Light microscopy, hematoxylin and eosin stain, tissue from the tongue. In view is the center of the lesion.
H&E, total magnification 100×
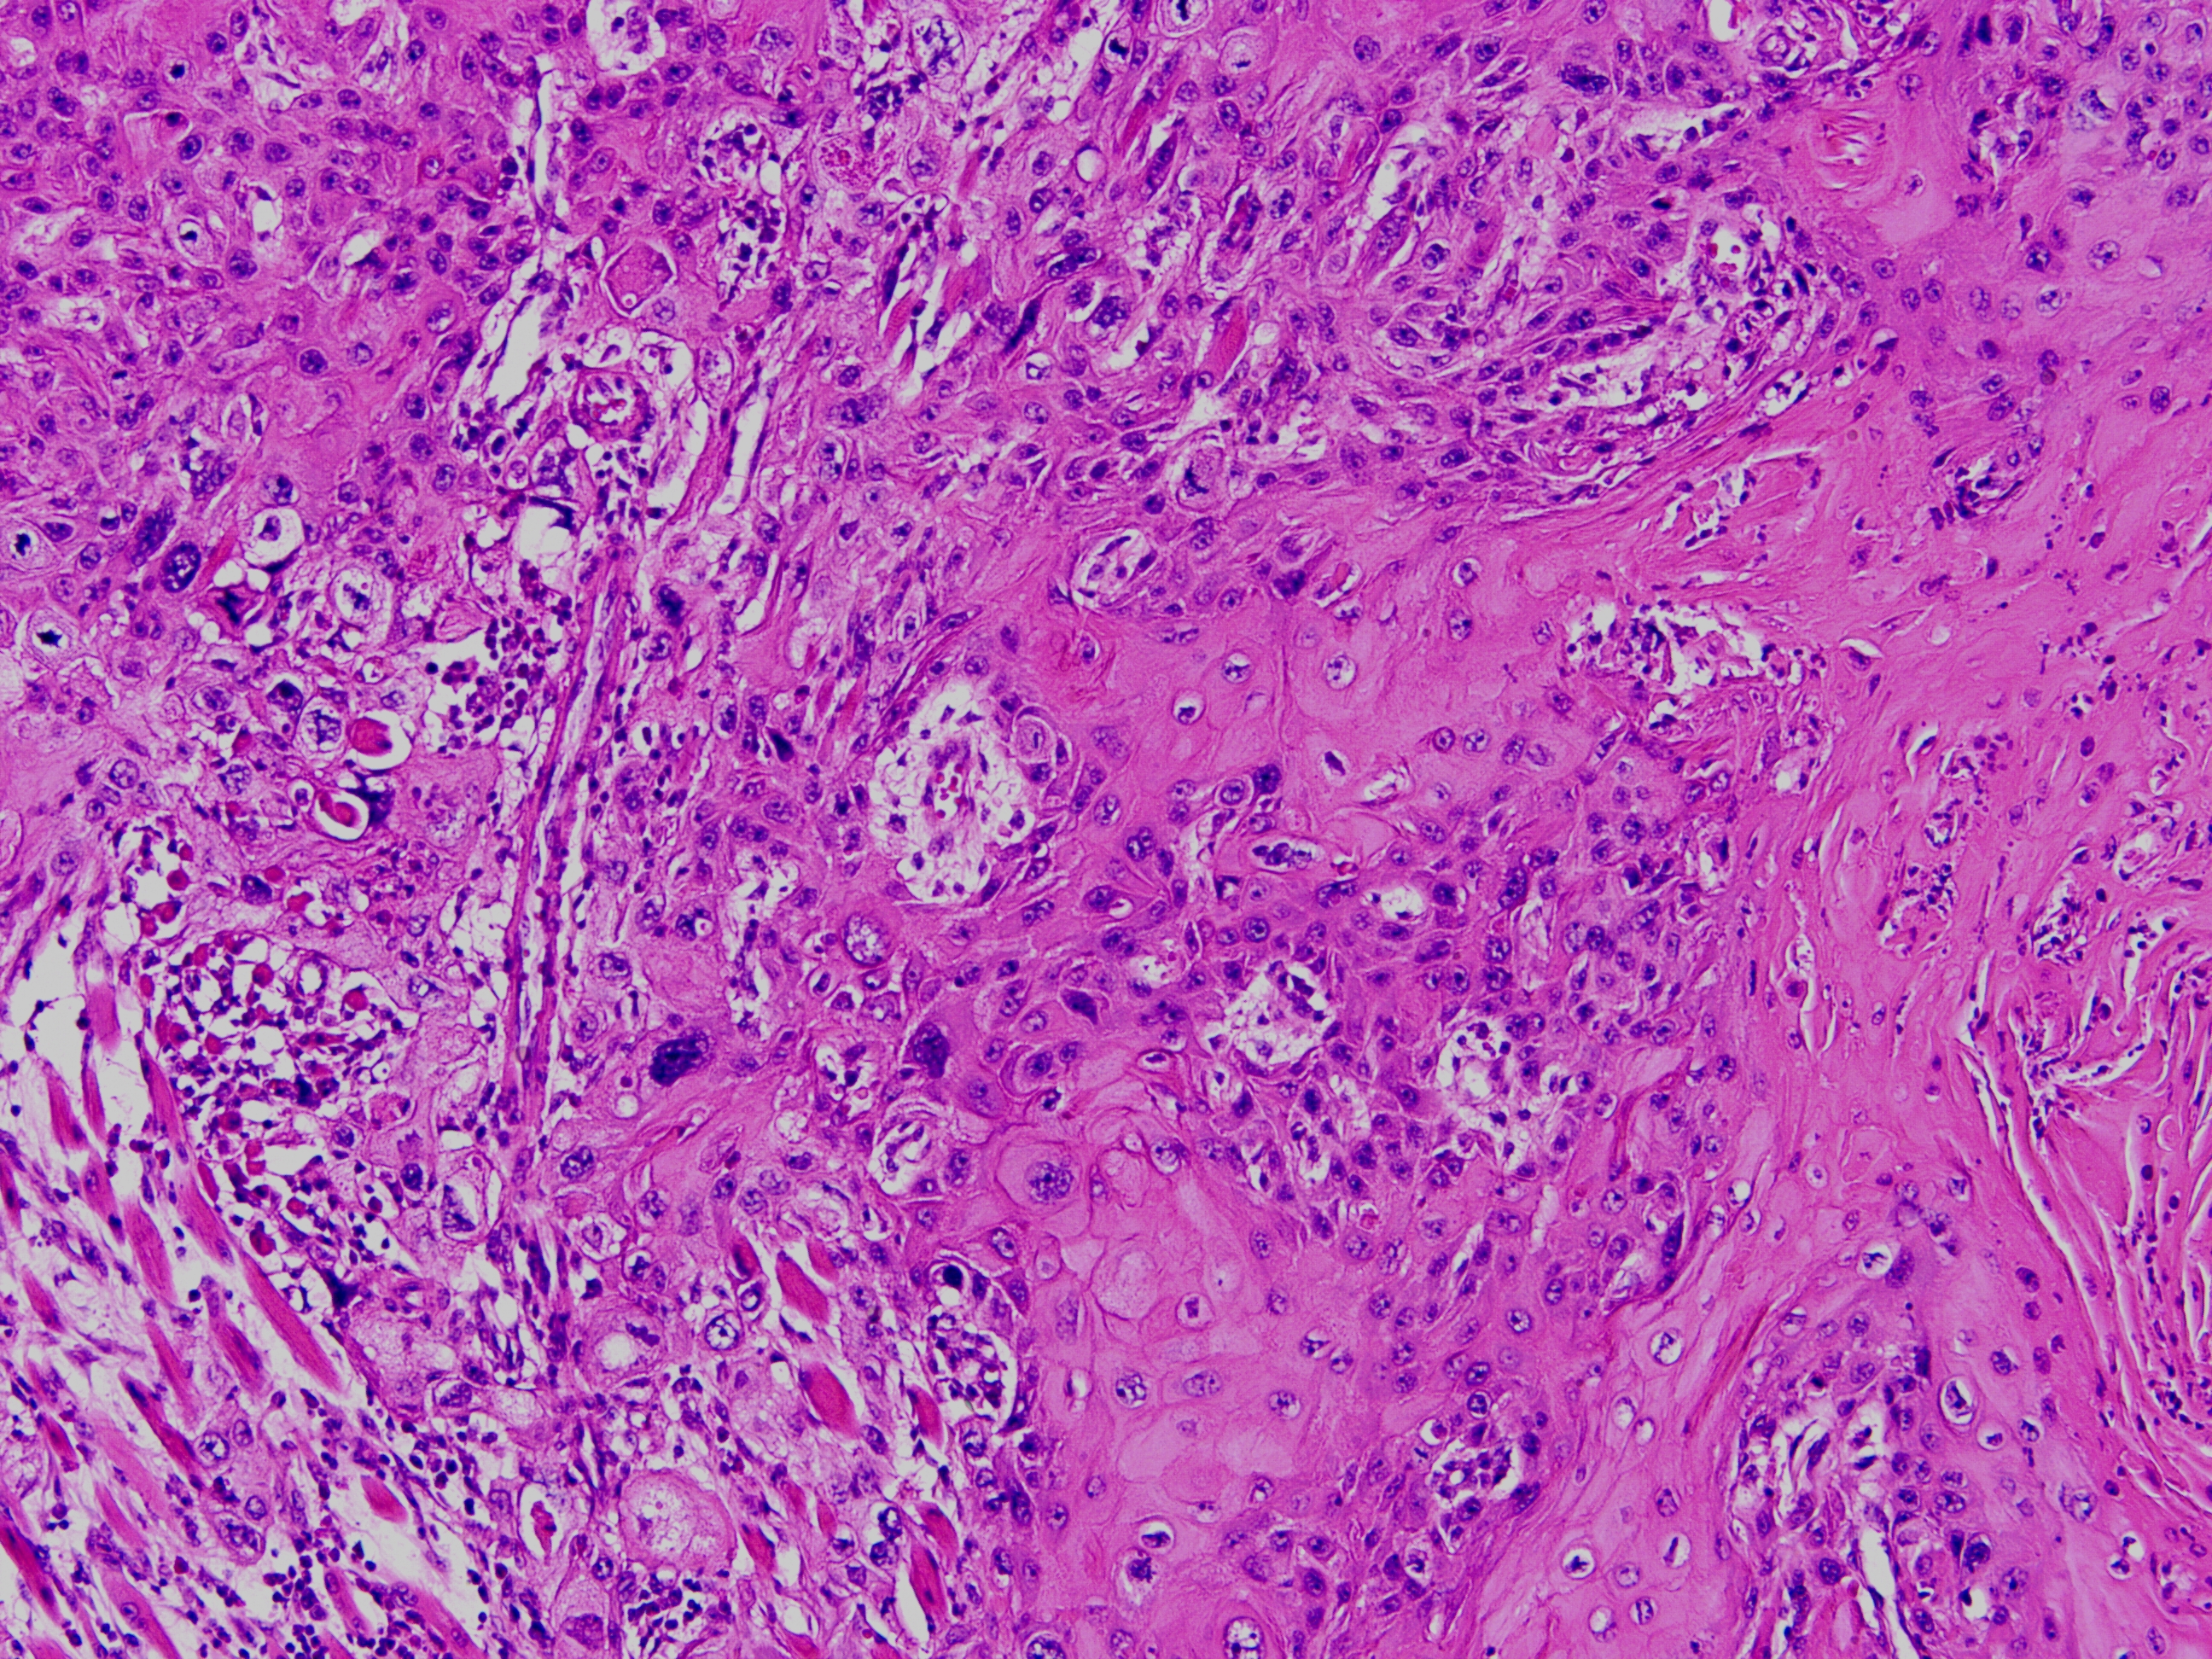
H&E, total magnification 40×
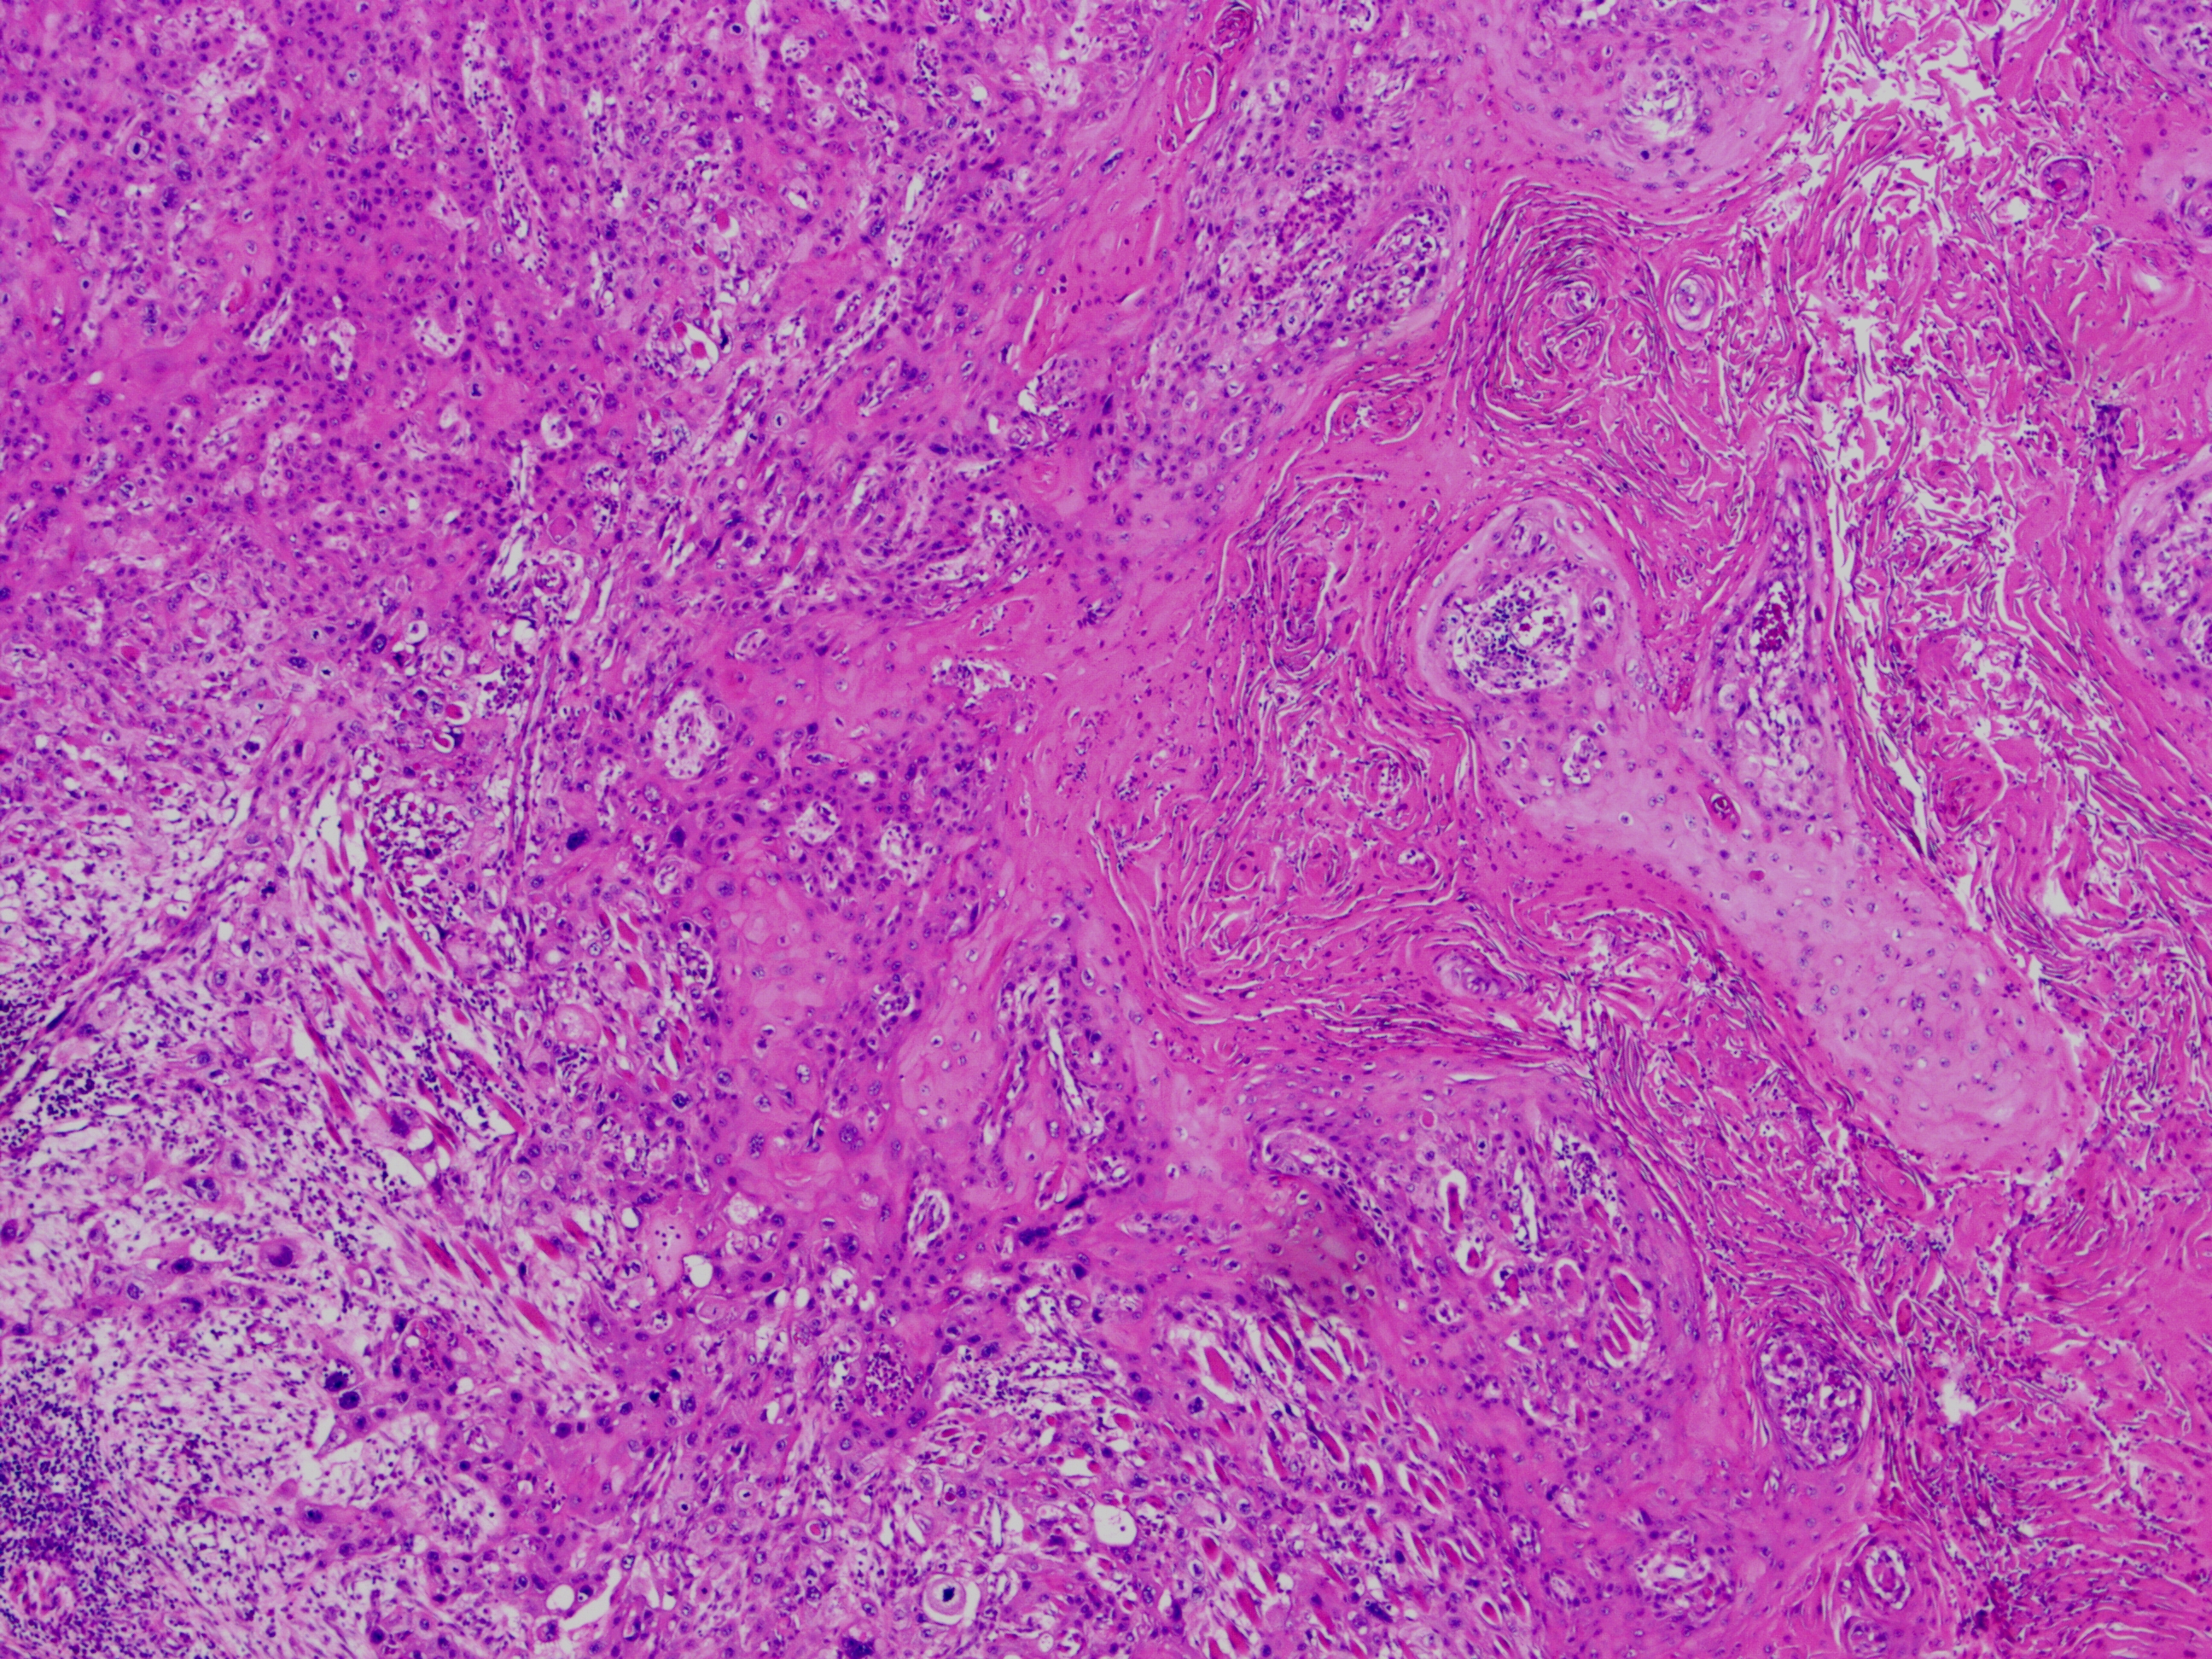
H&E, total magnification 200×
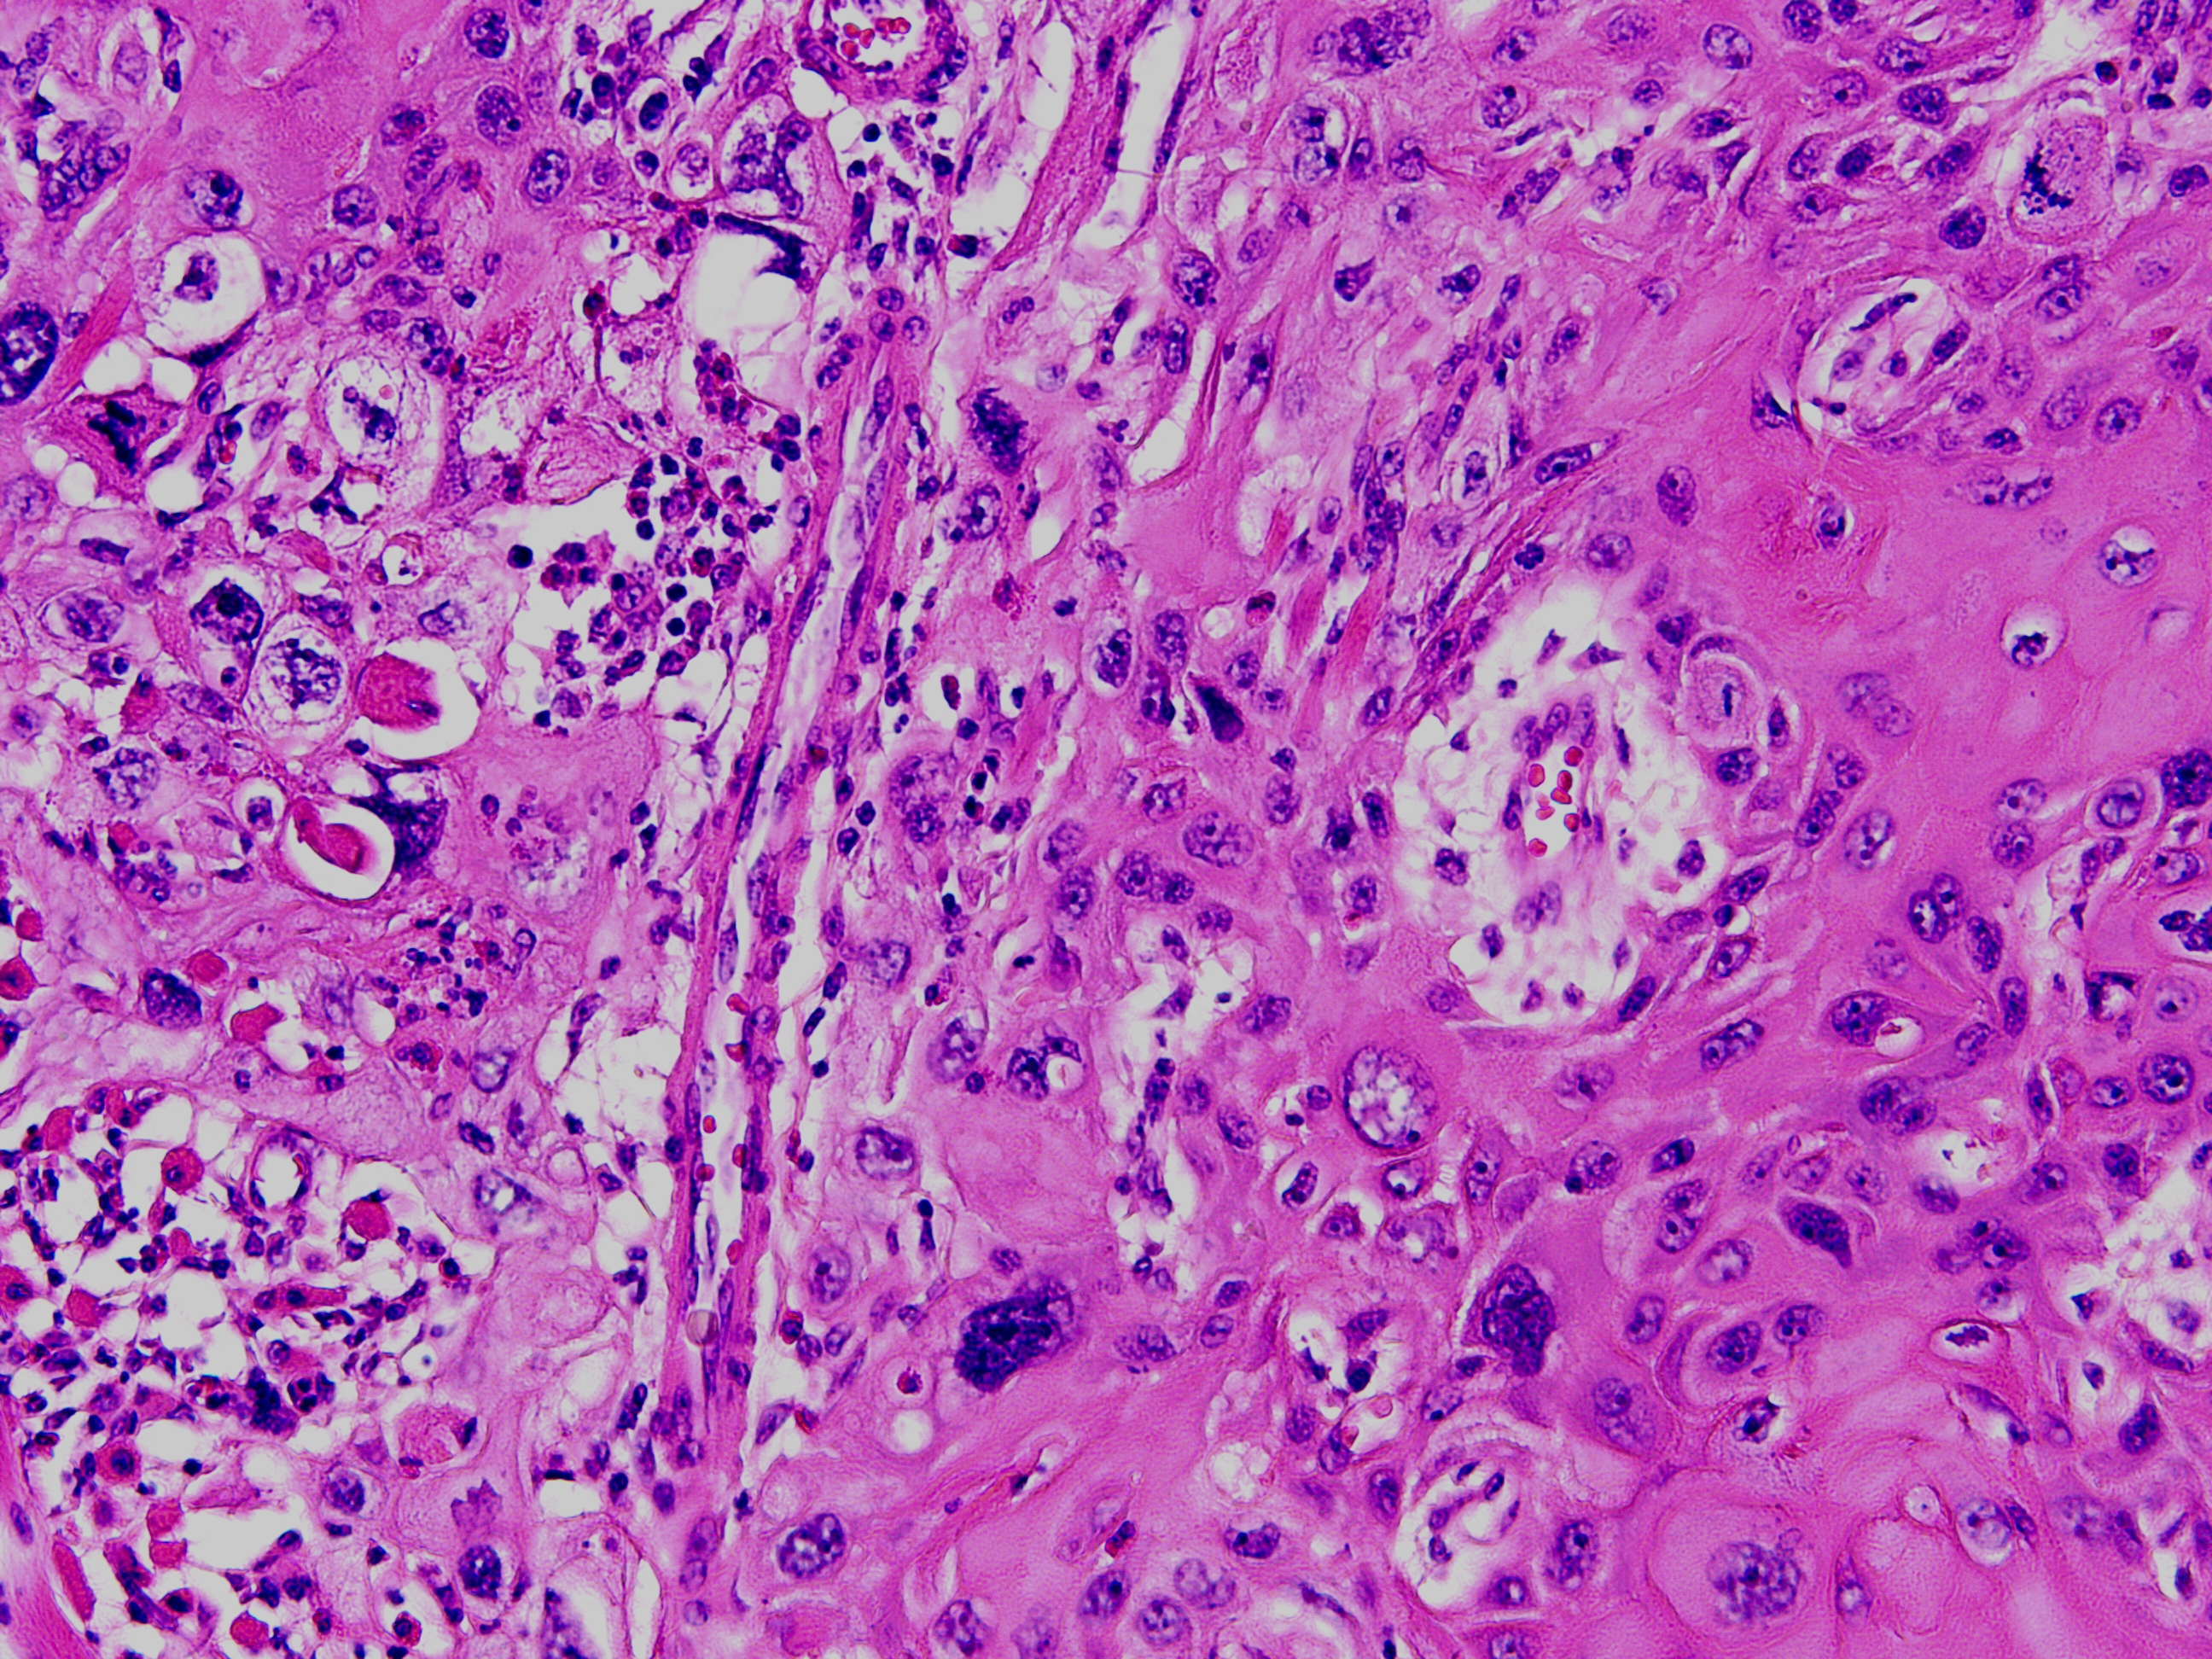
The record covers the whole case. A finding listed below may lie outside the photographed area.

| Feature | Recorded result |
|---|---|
| Diagnosis | oral squamous cell carcinoma |
| Tumor differentiation | moderately differentiated |
| Perineural invasion (PNI) | none recorded |
| Intravascular tumor emboli | none recorded |
| Regional lymph node metastasis | none recorded |
| Resection margin | clear of tumor |